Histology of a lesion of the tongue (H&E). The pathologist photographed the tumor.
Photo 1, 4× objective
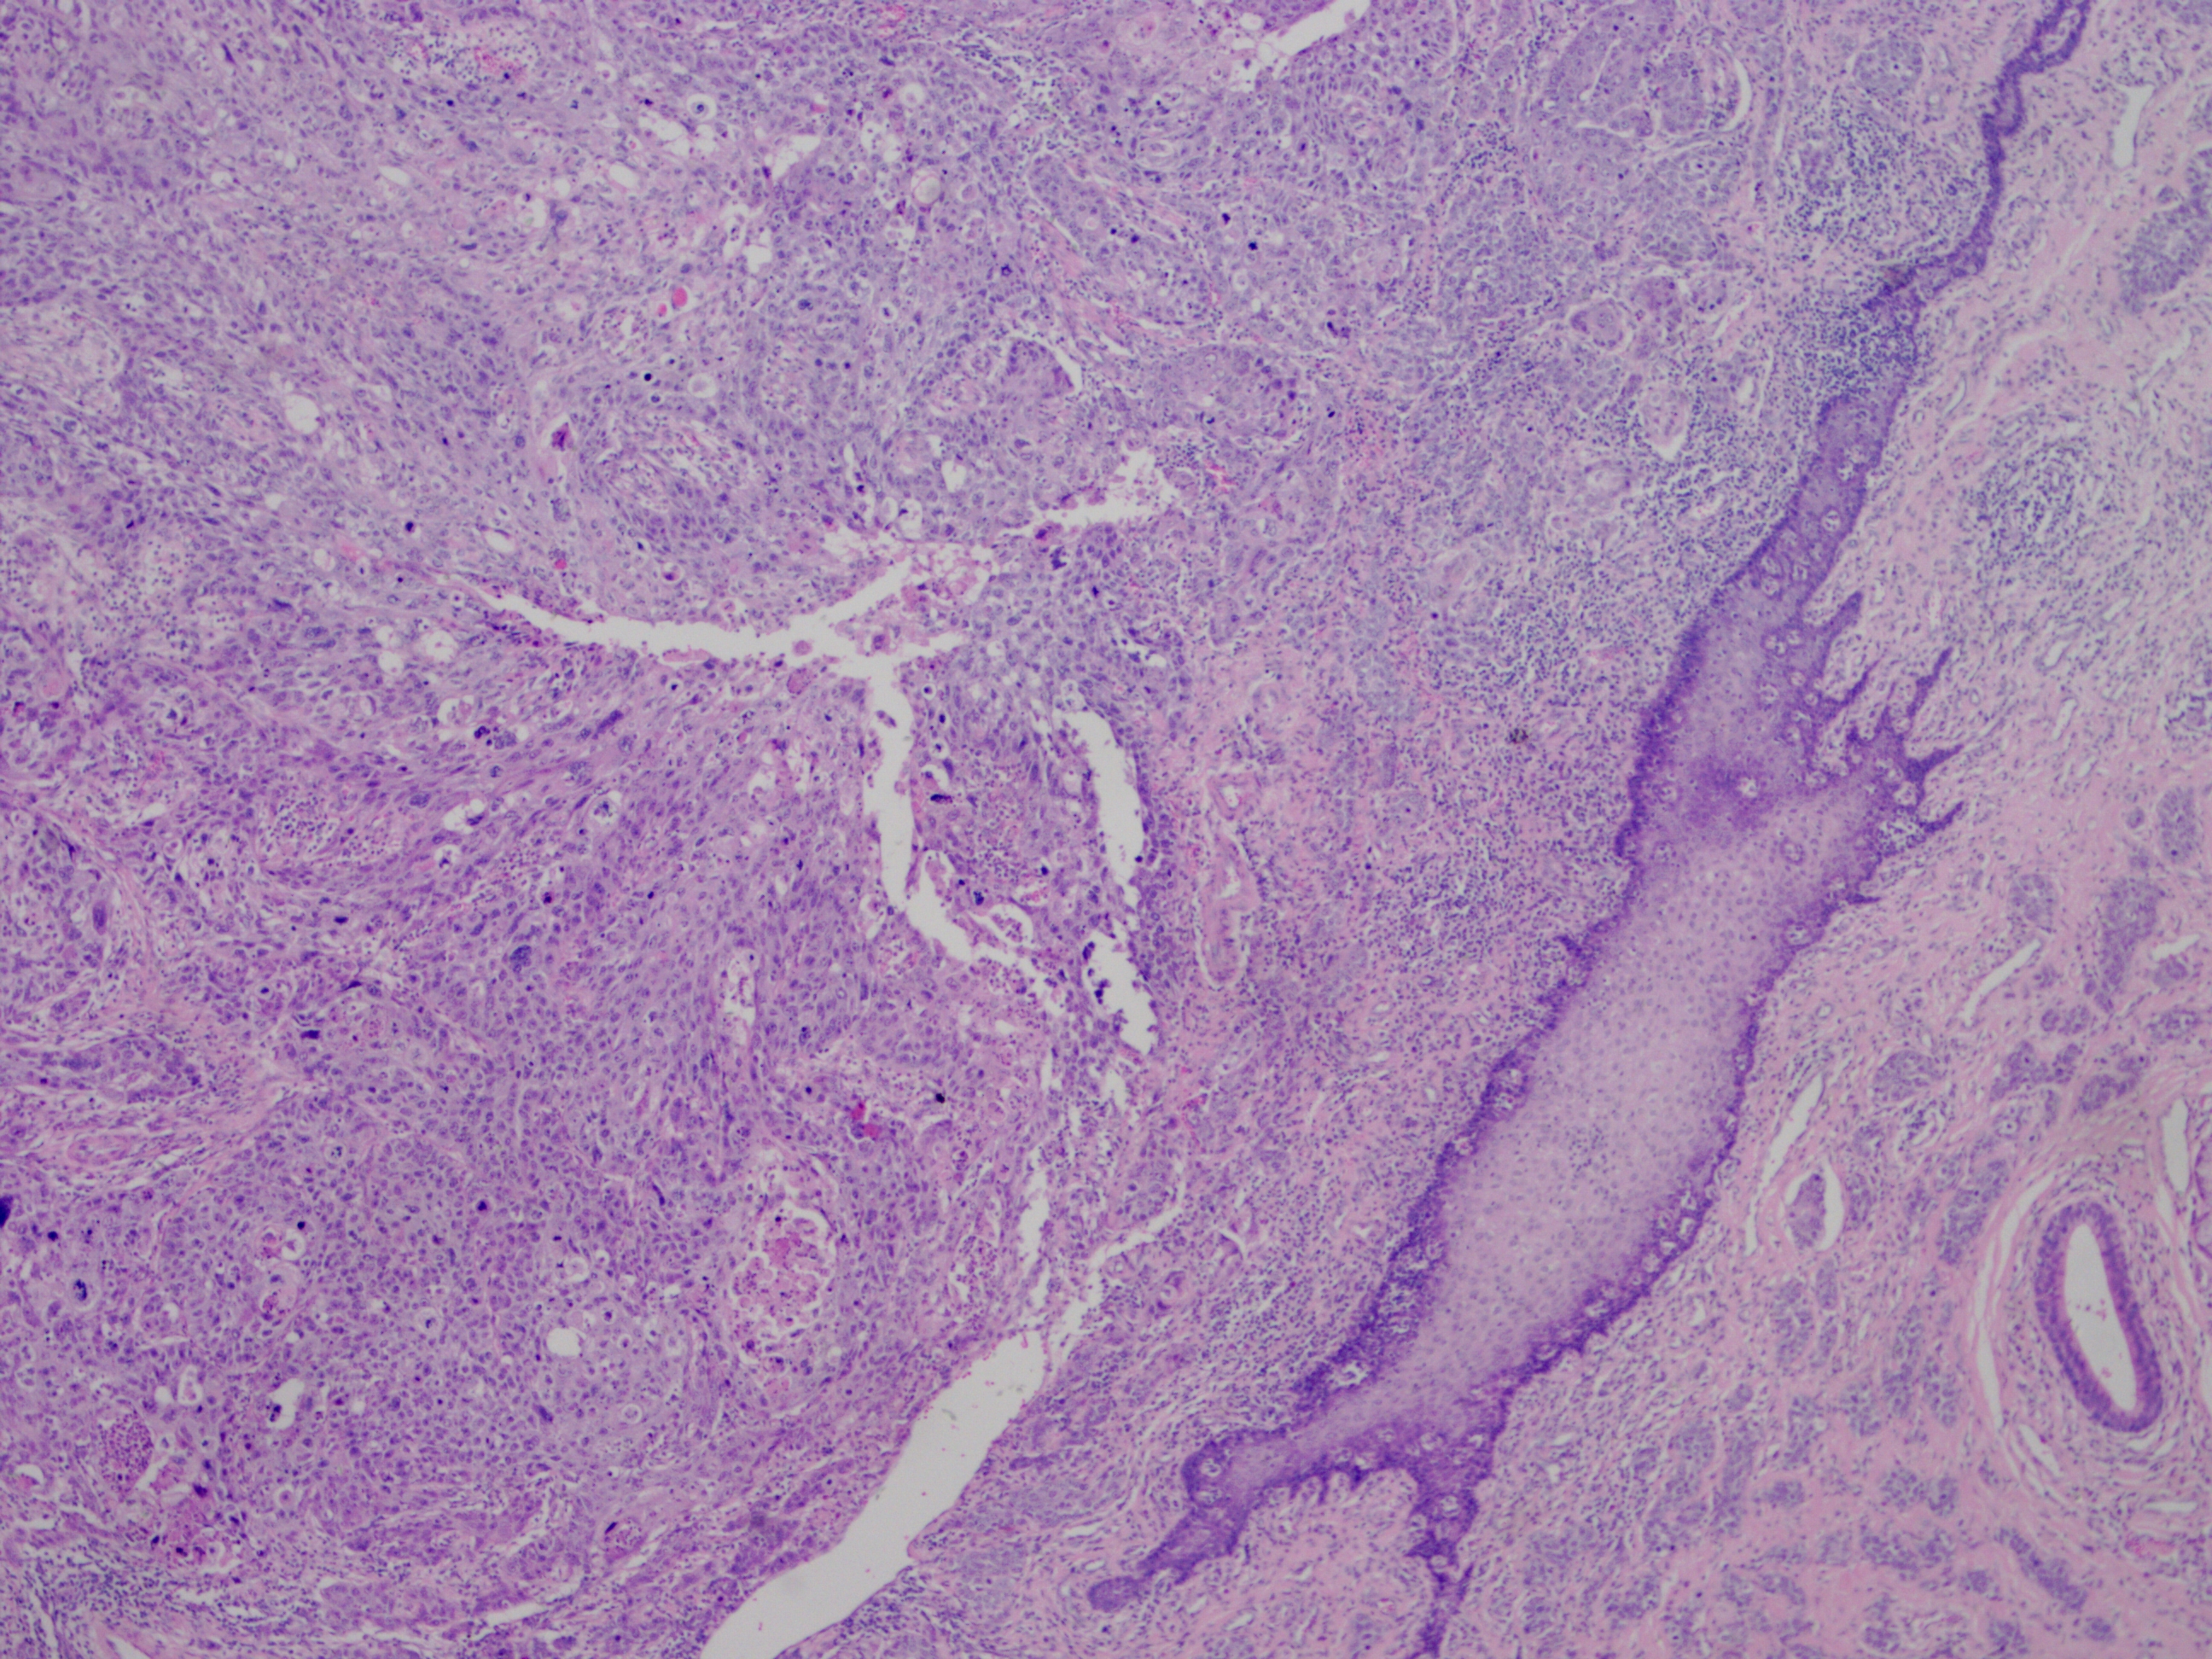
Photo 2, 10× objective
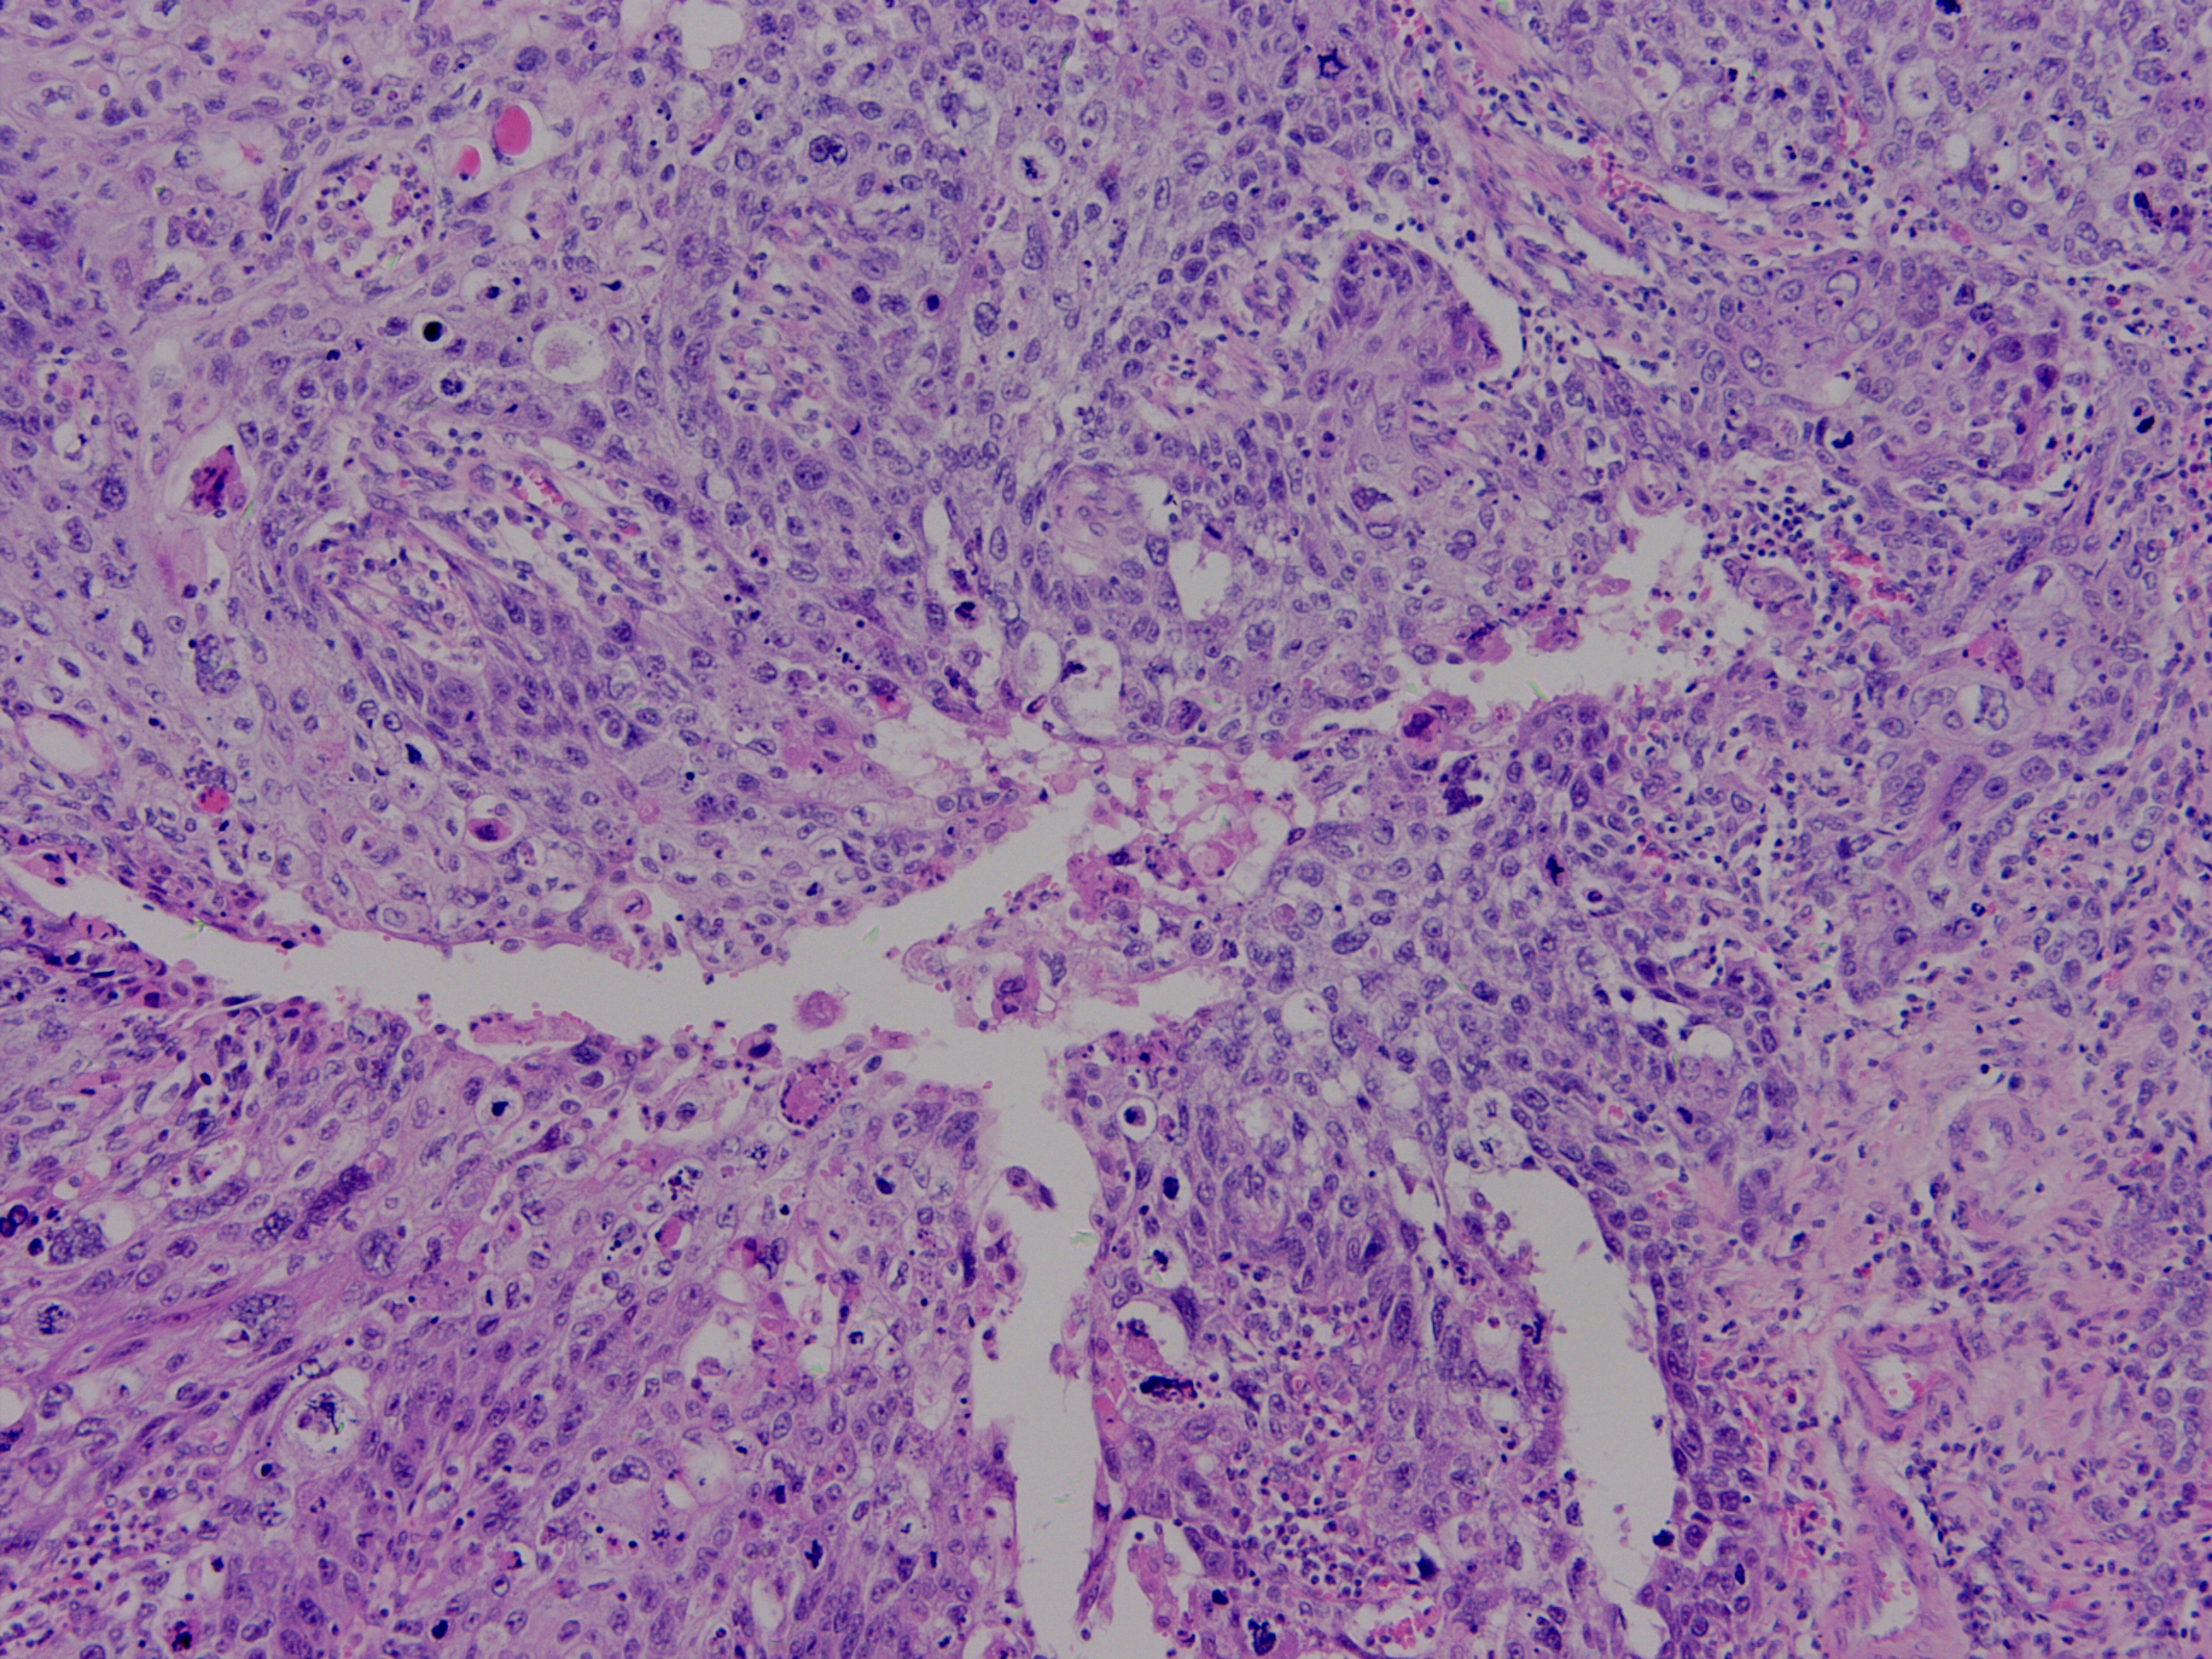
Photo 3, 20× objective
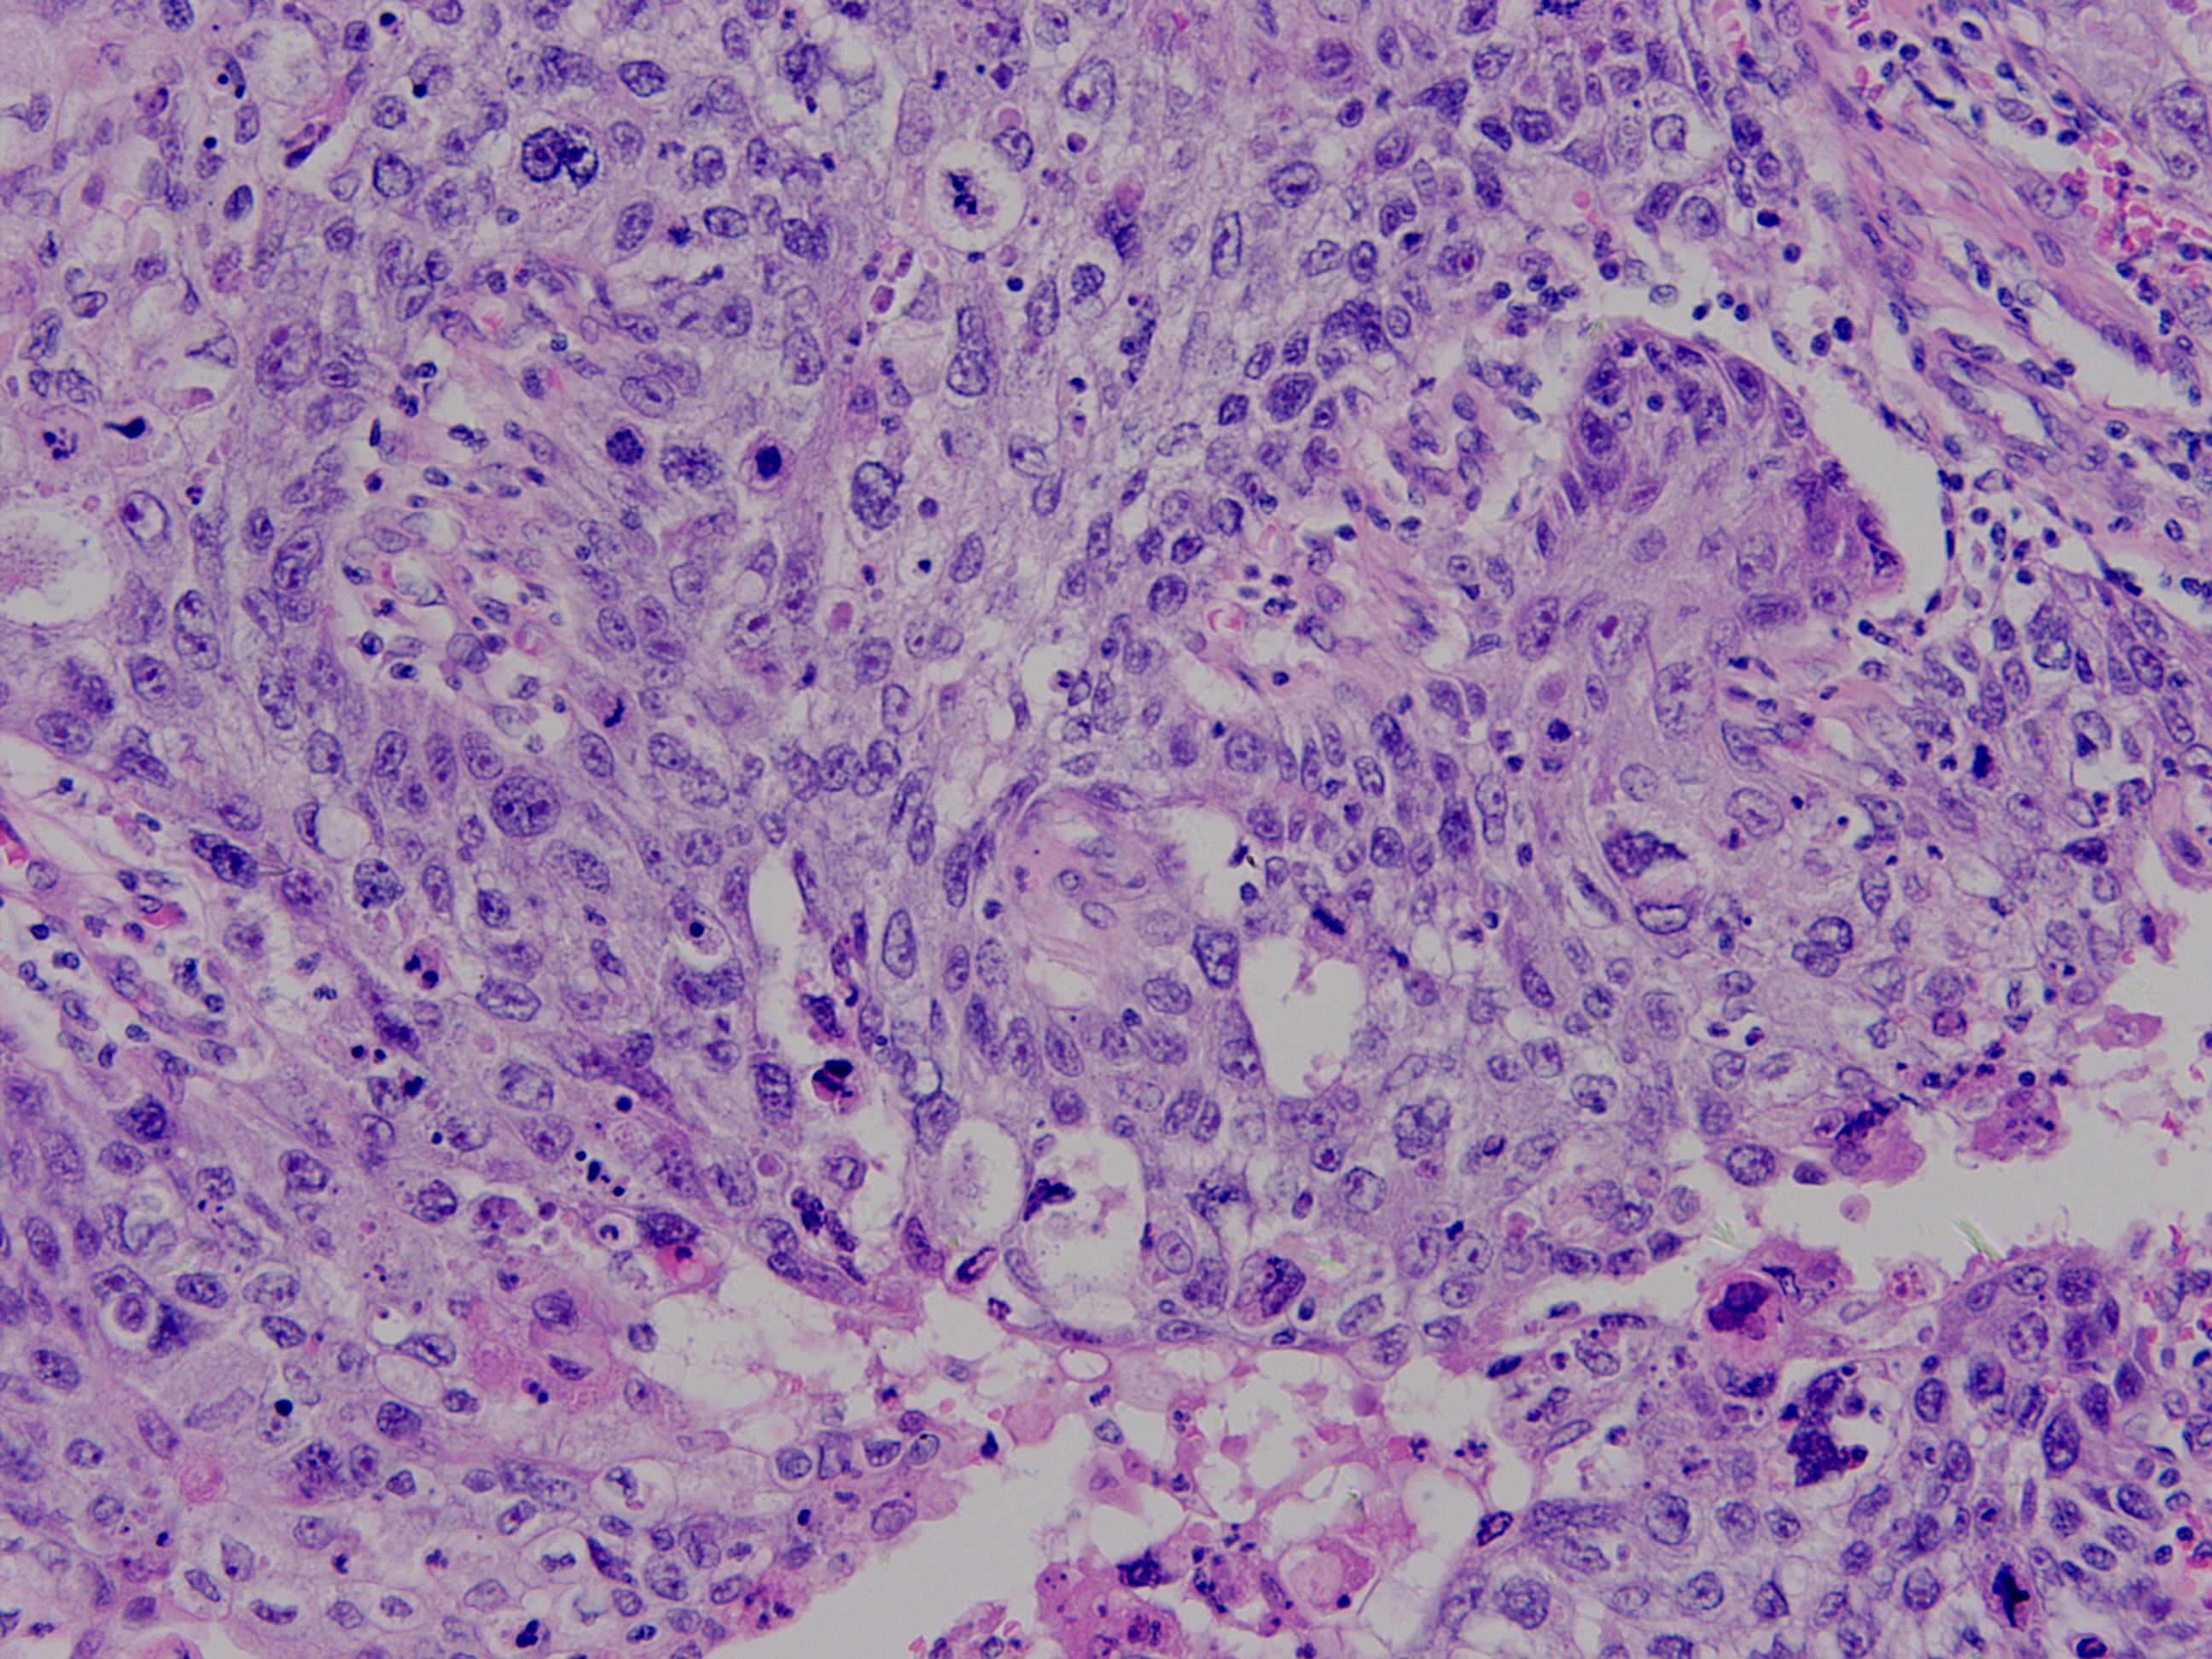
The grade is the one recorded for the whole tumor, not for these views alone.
The tumor was diagnosed as poorly differentiated oral squamous cell carcinoma.